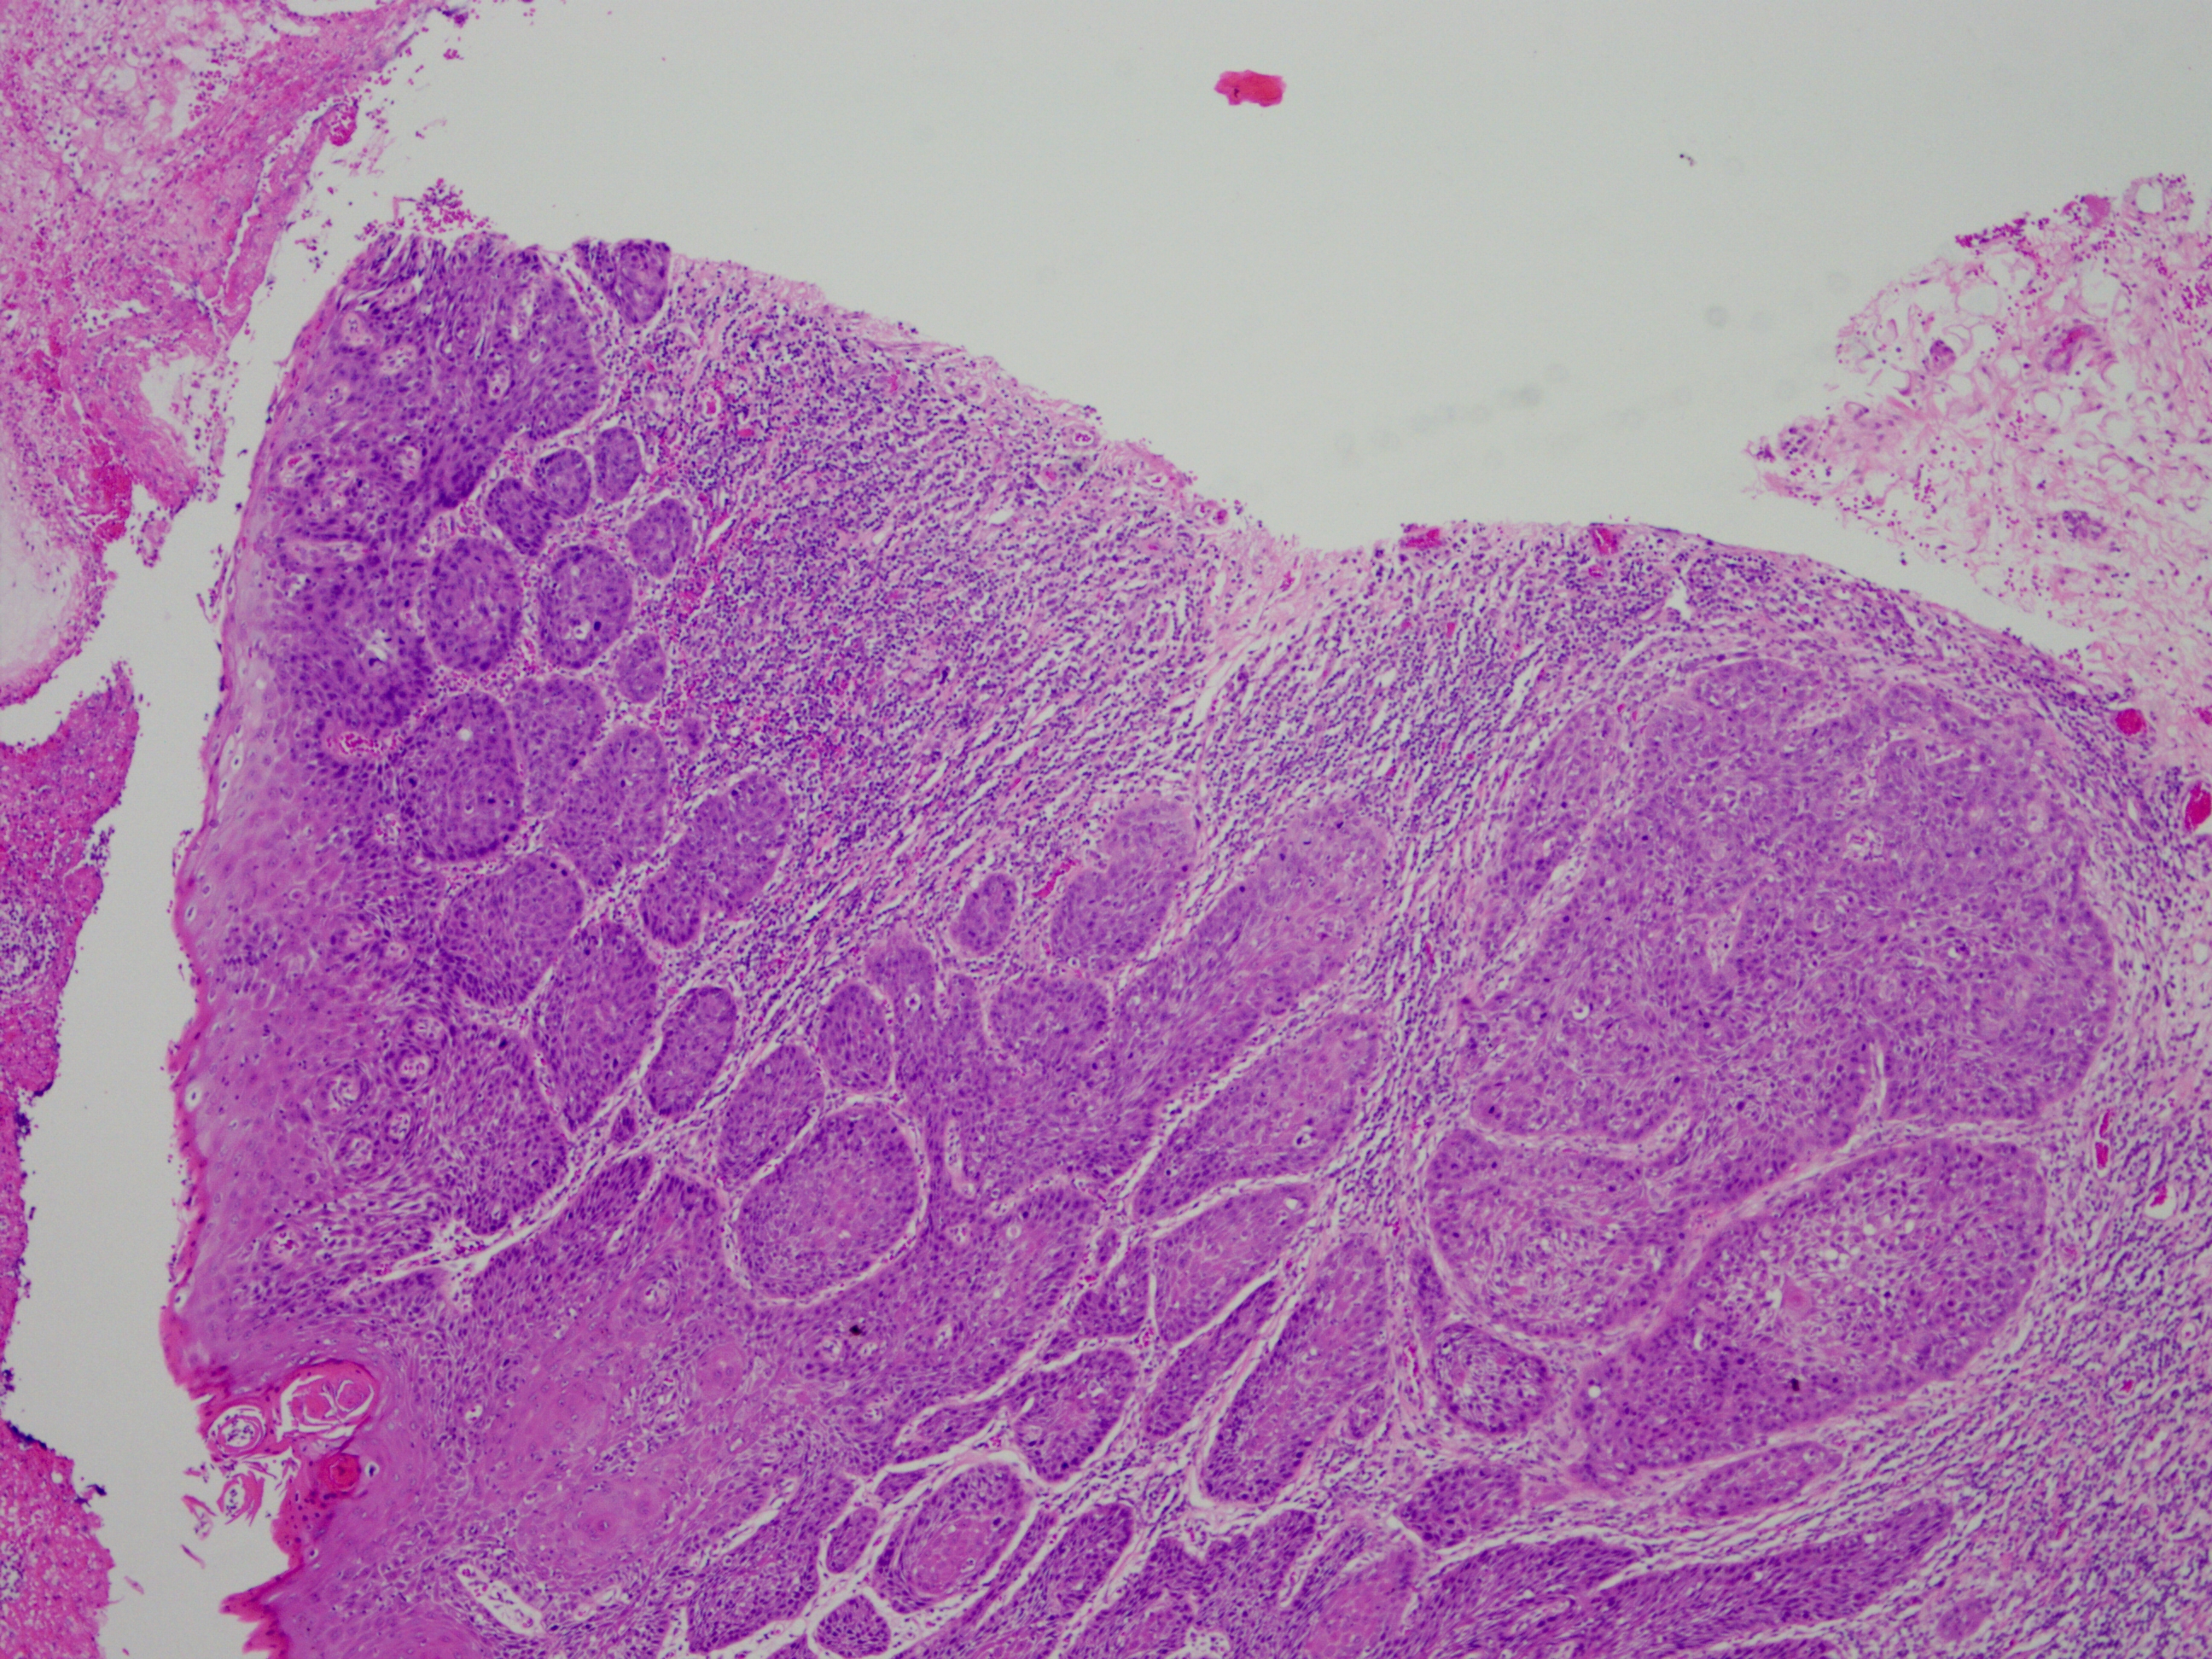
Image 1: H&E stain, original magnification ×40.
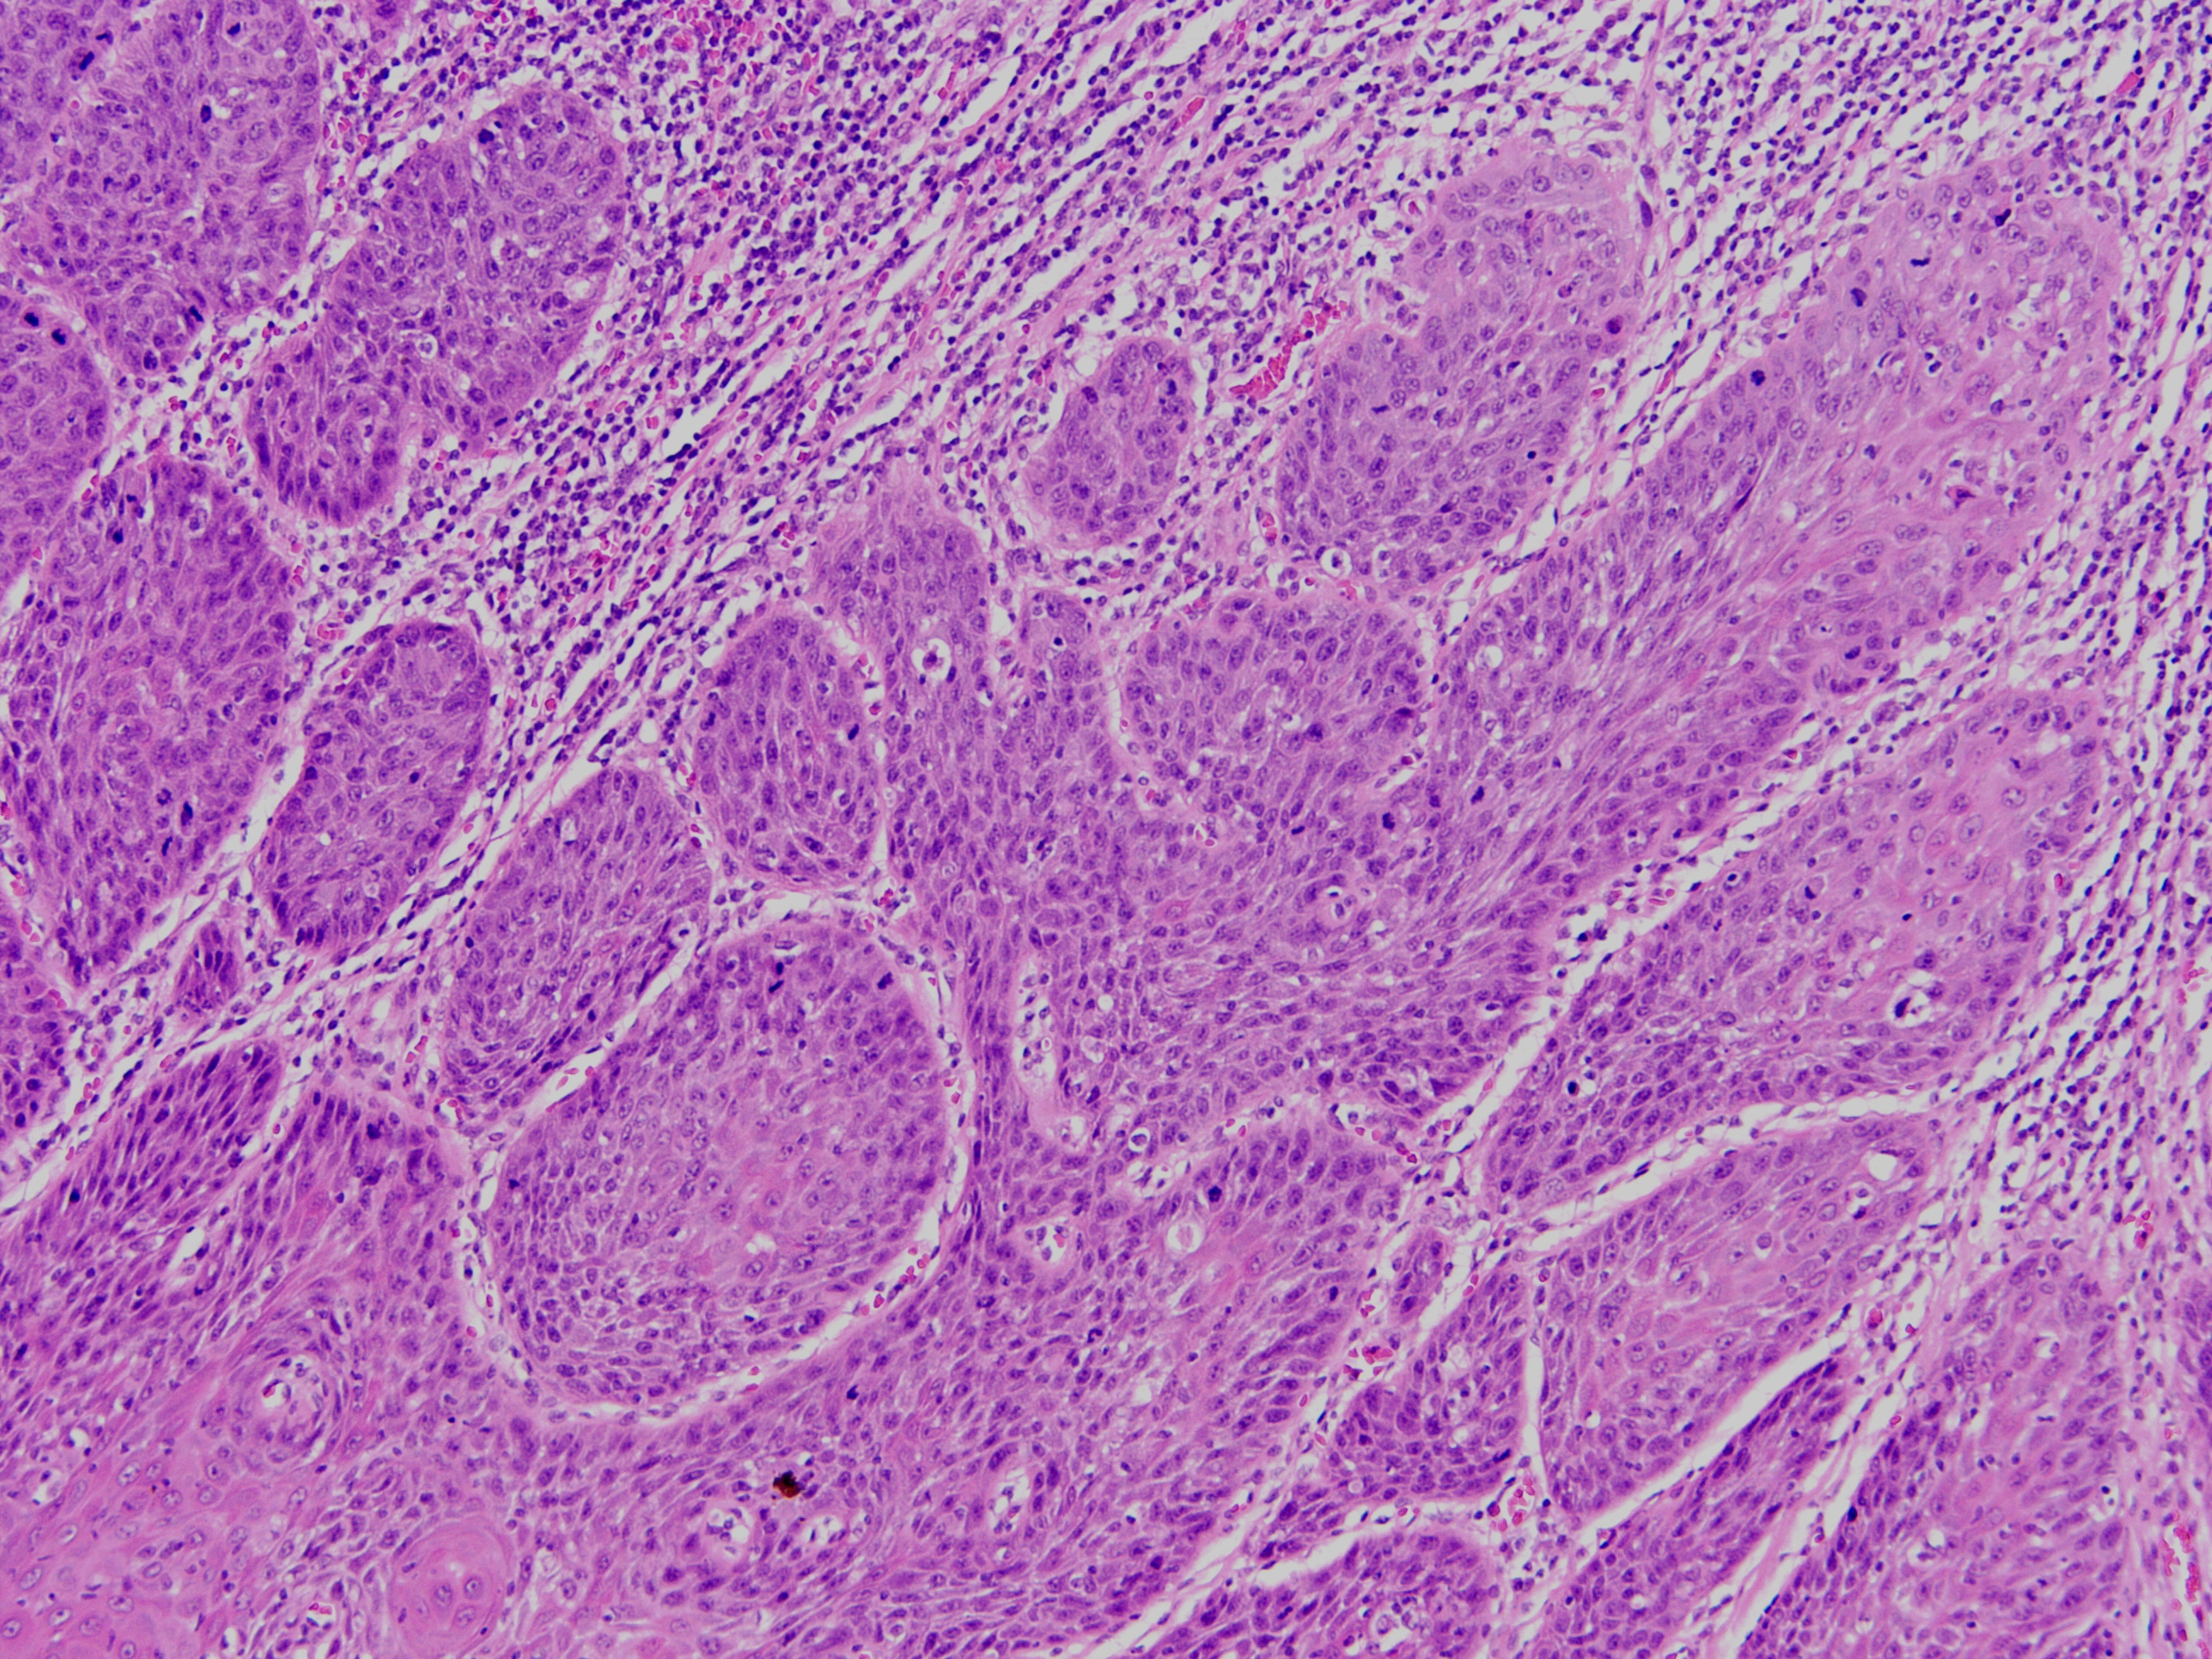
Image 2: H&E stain, original magnification ×100.
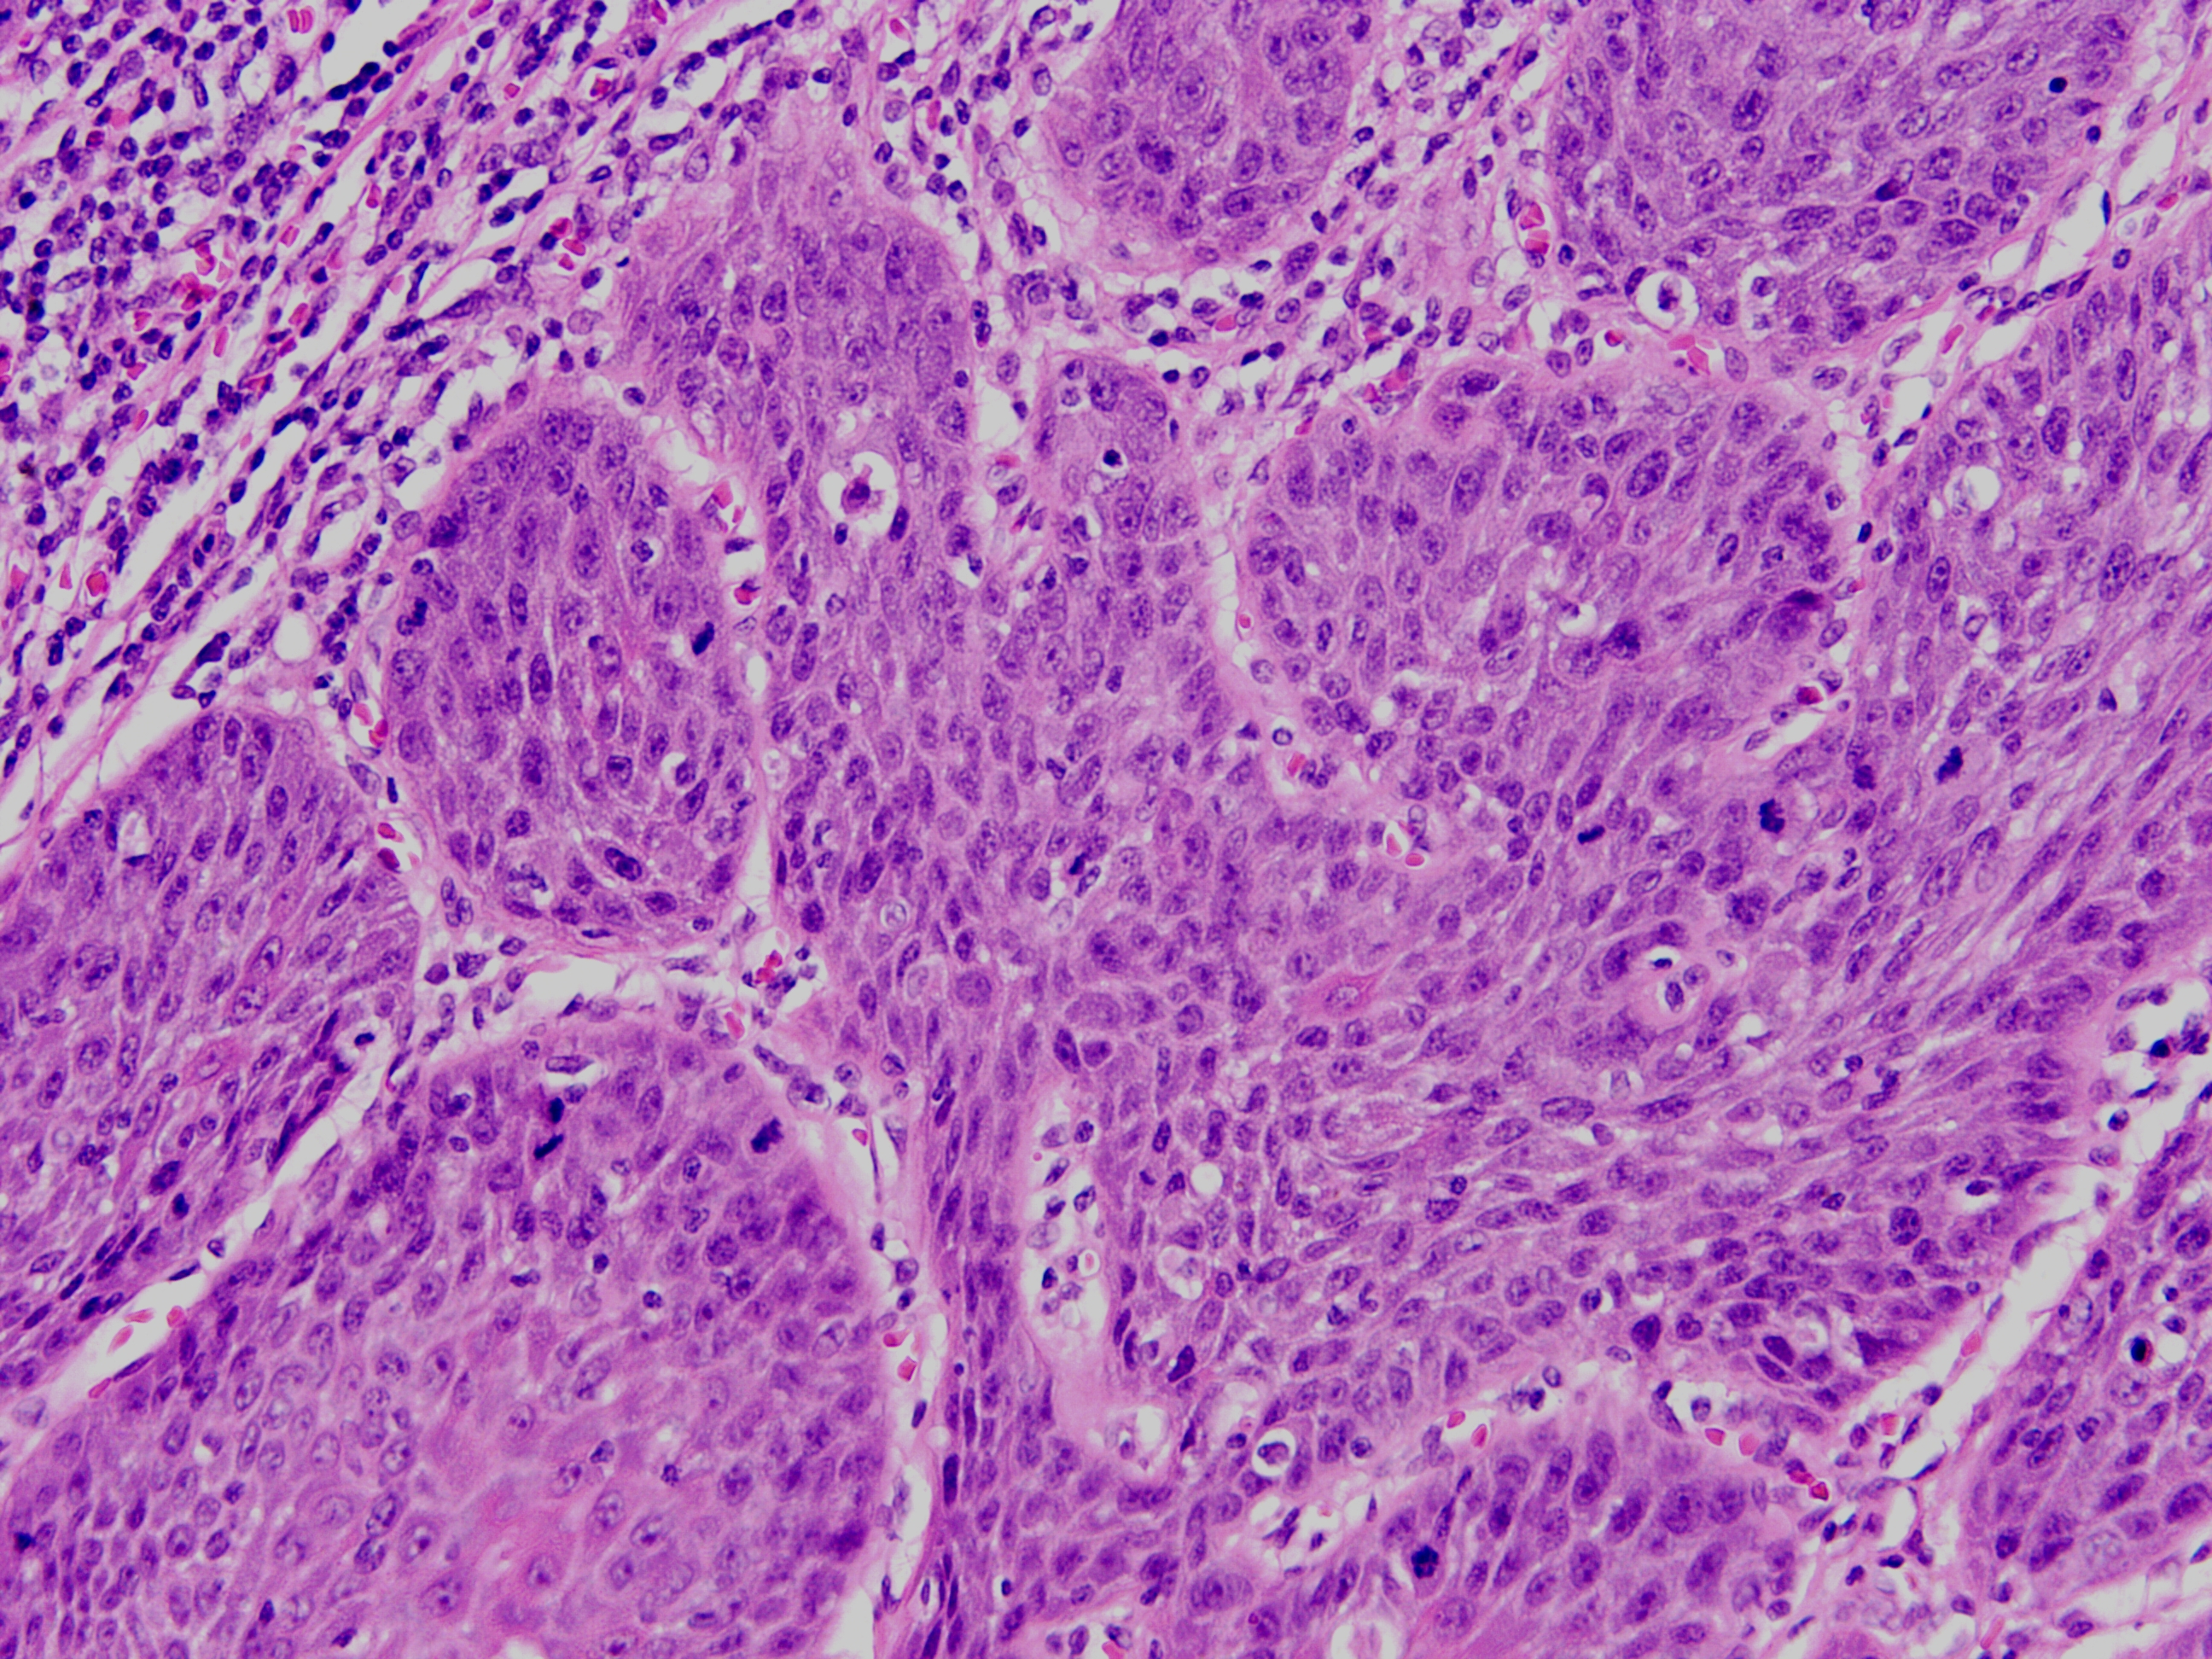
Image 3: H&E stain, original magnification ×200.
Paraffin section from the tongue, H&E: three views of one area from the lesion.
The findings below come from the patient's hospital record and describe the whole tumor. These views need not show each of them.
Pathology gave a diagnosis of oral squamous cell carcinoma, moderately differentiated. No evidence of perineural invasion, vascular invasion or metastasis to head and neck lymph nodes is recorded. The record gives the resection margin as negative.